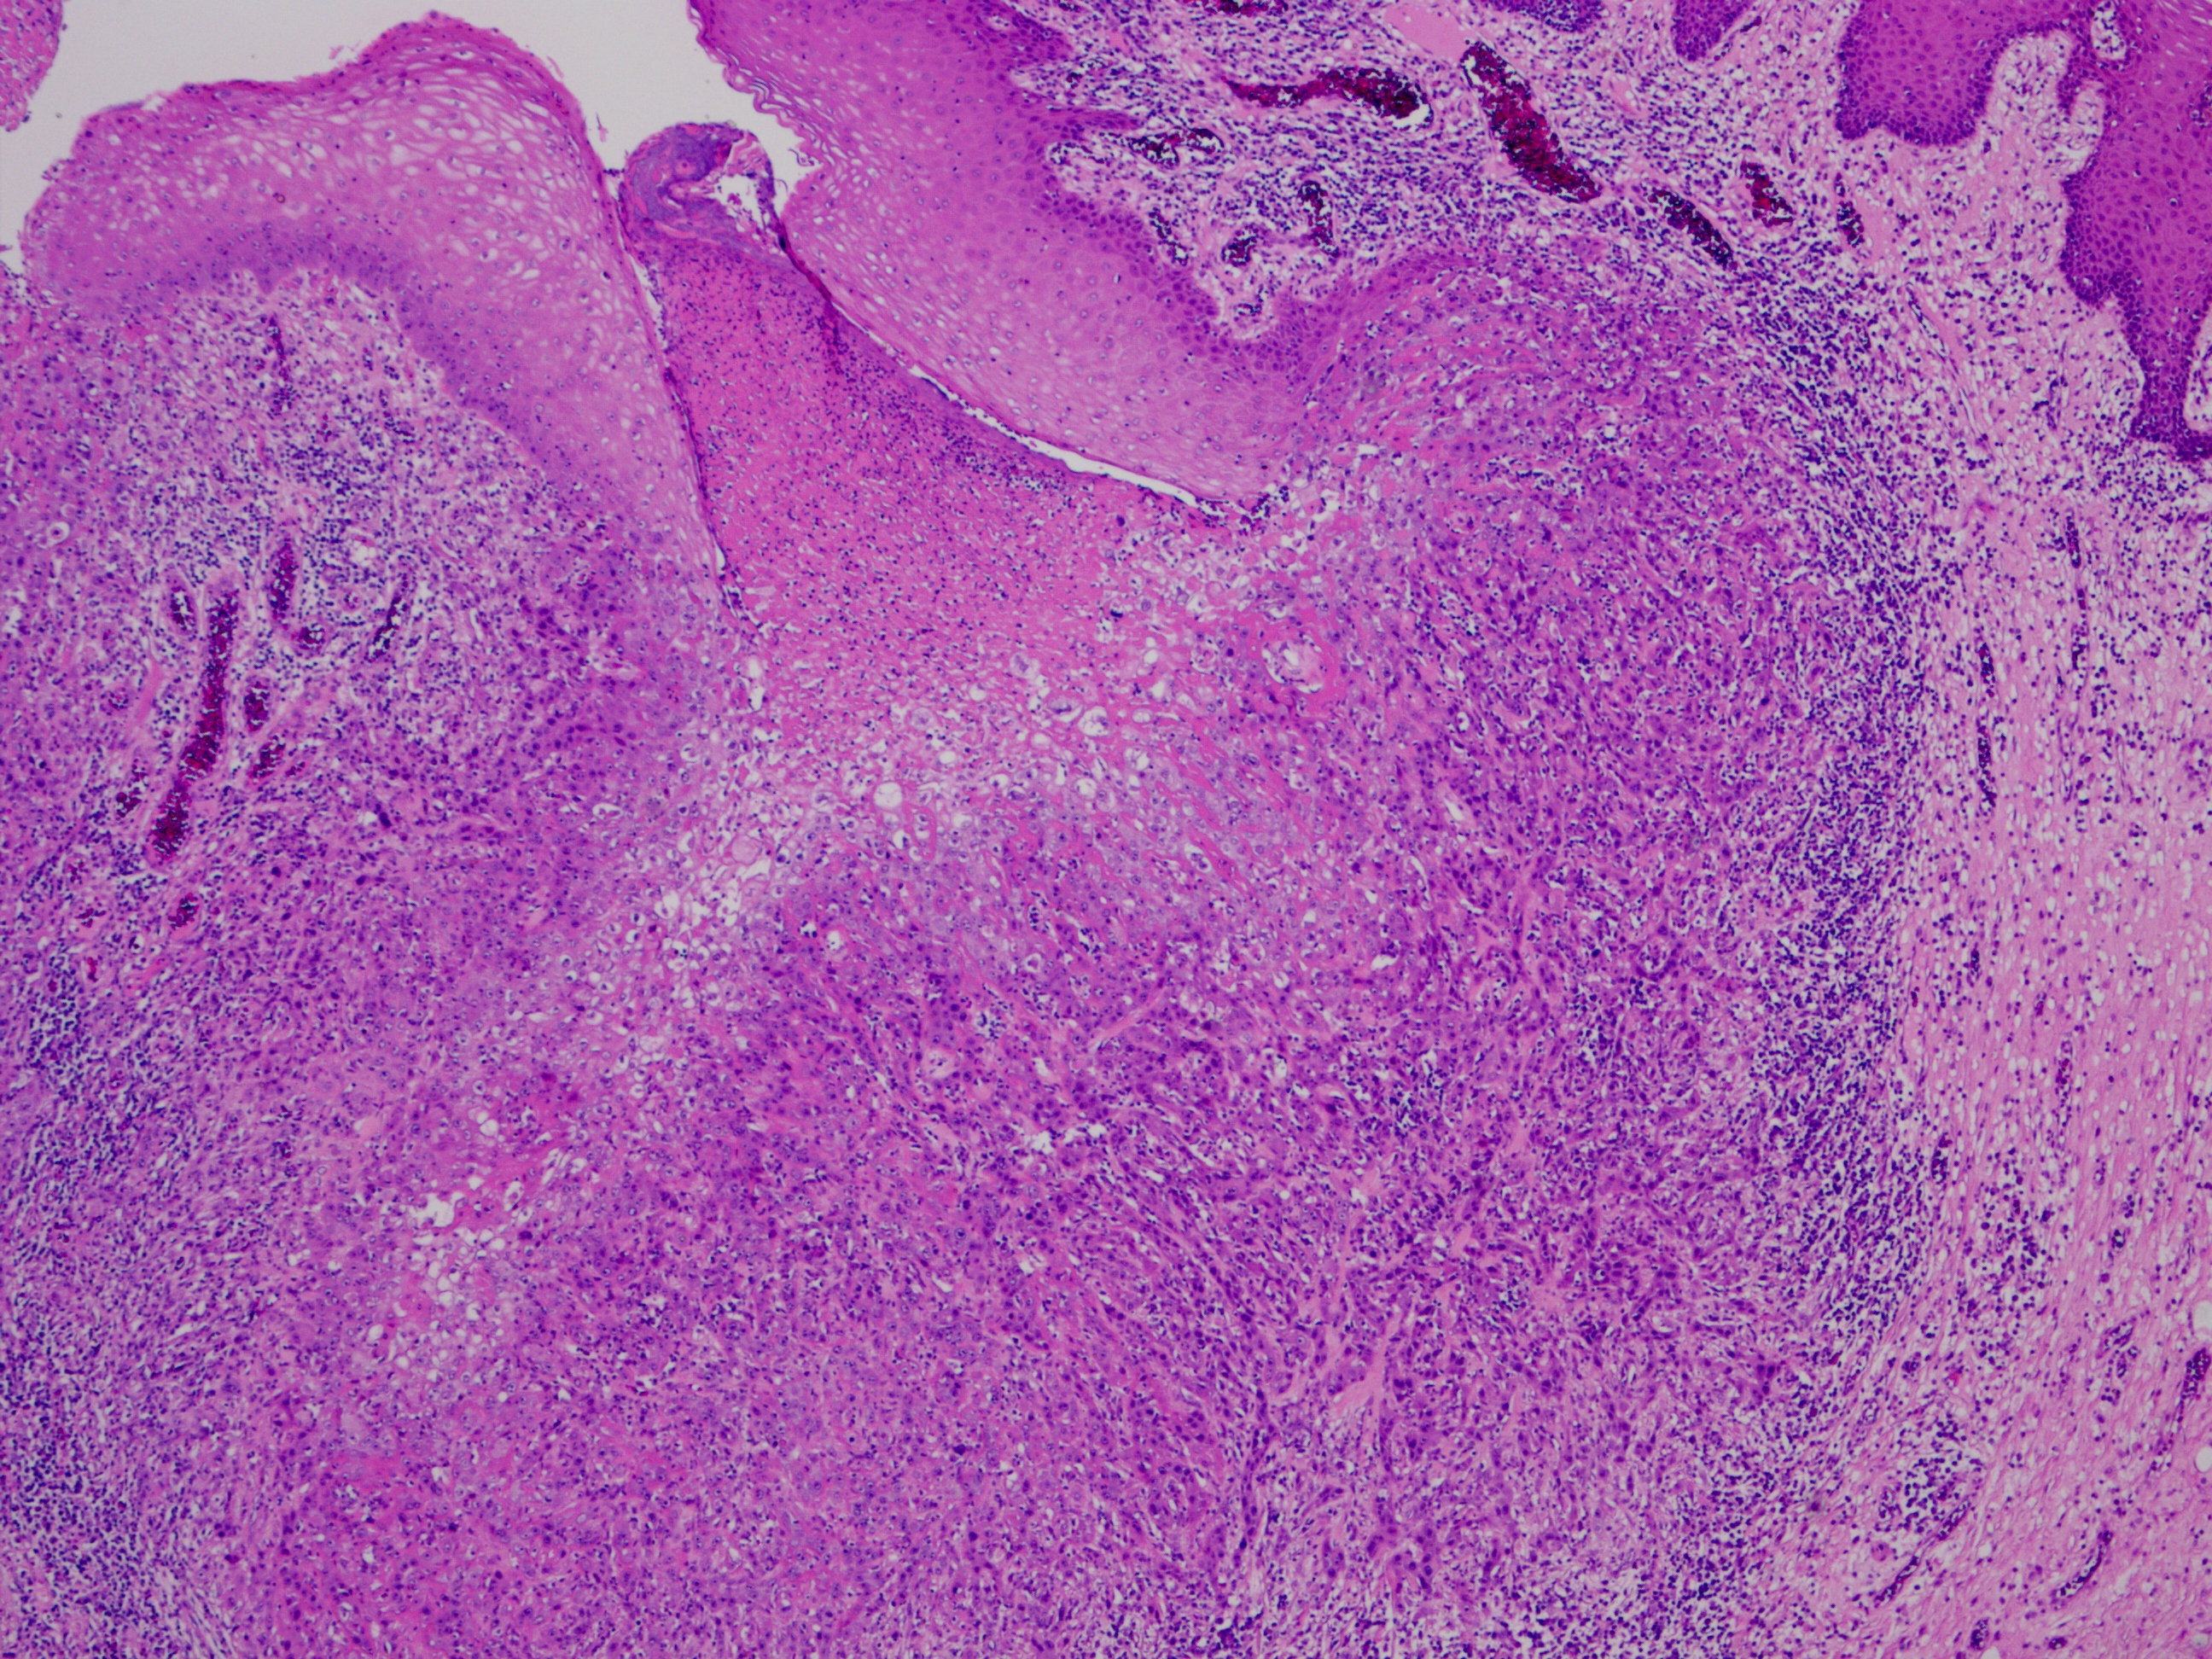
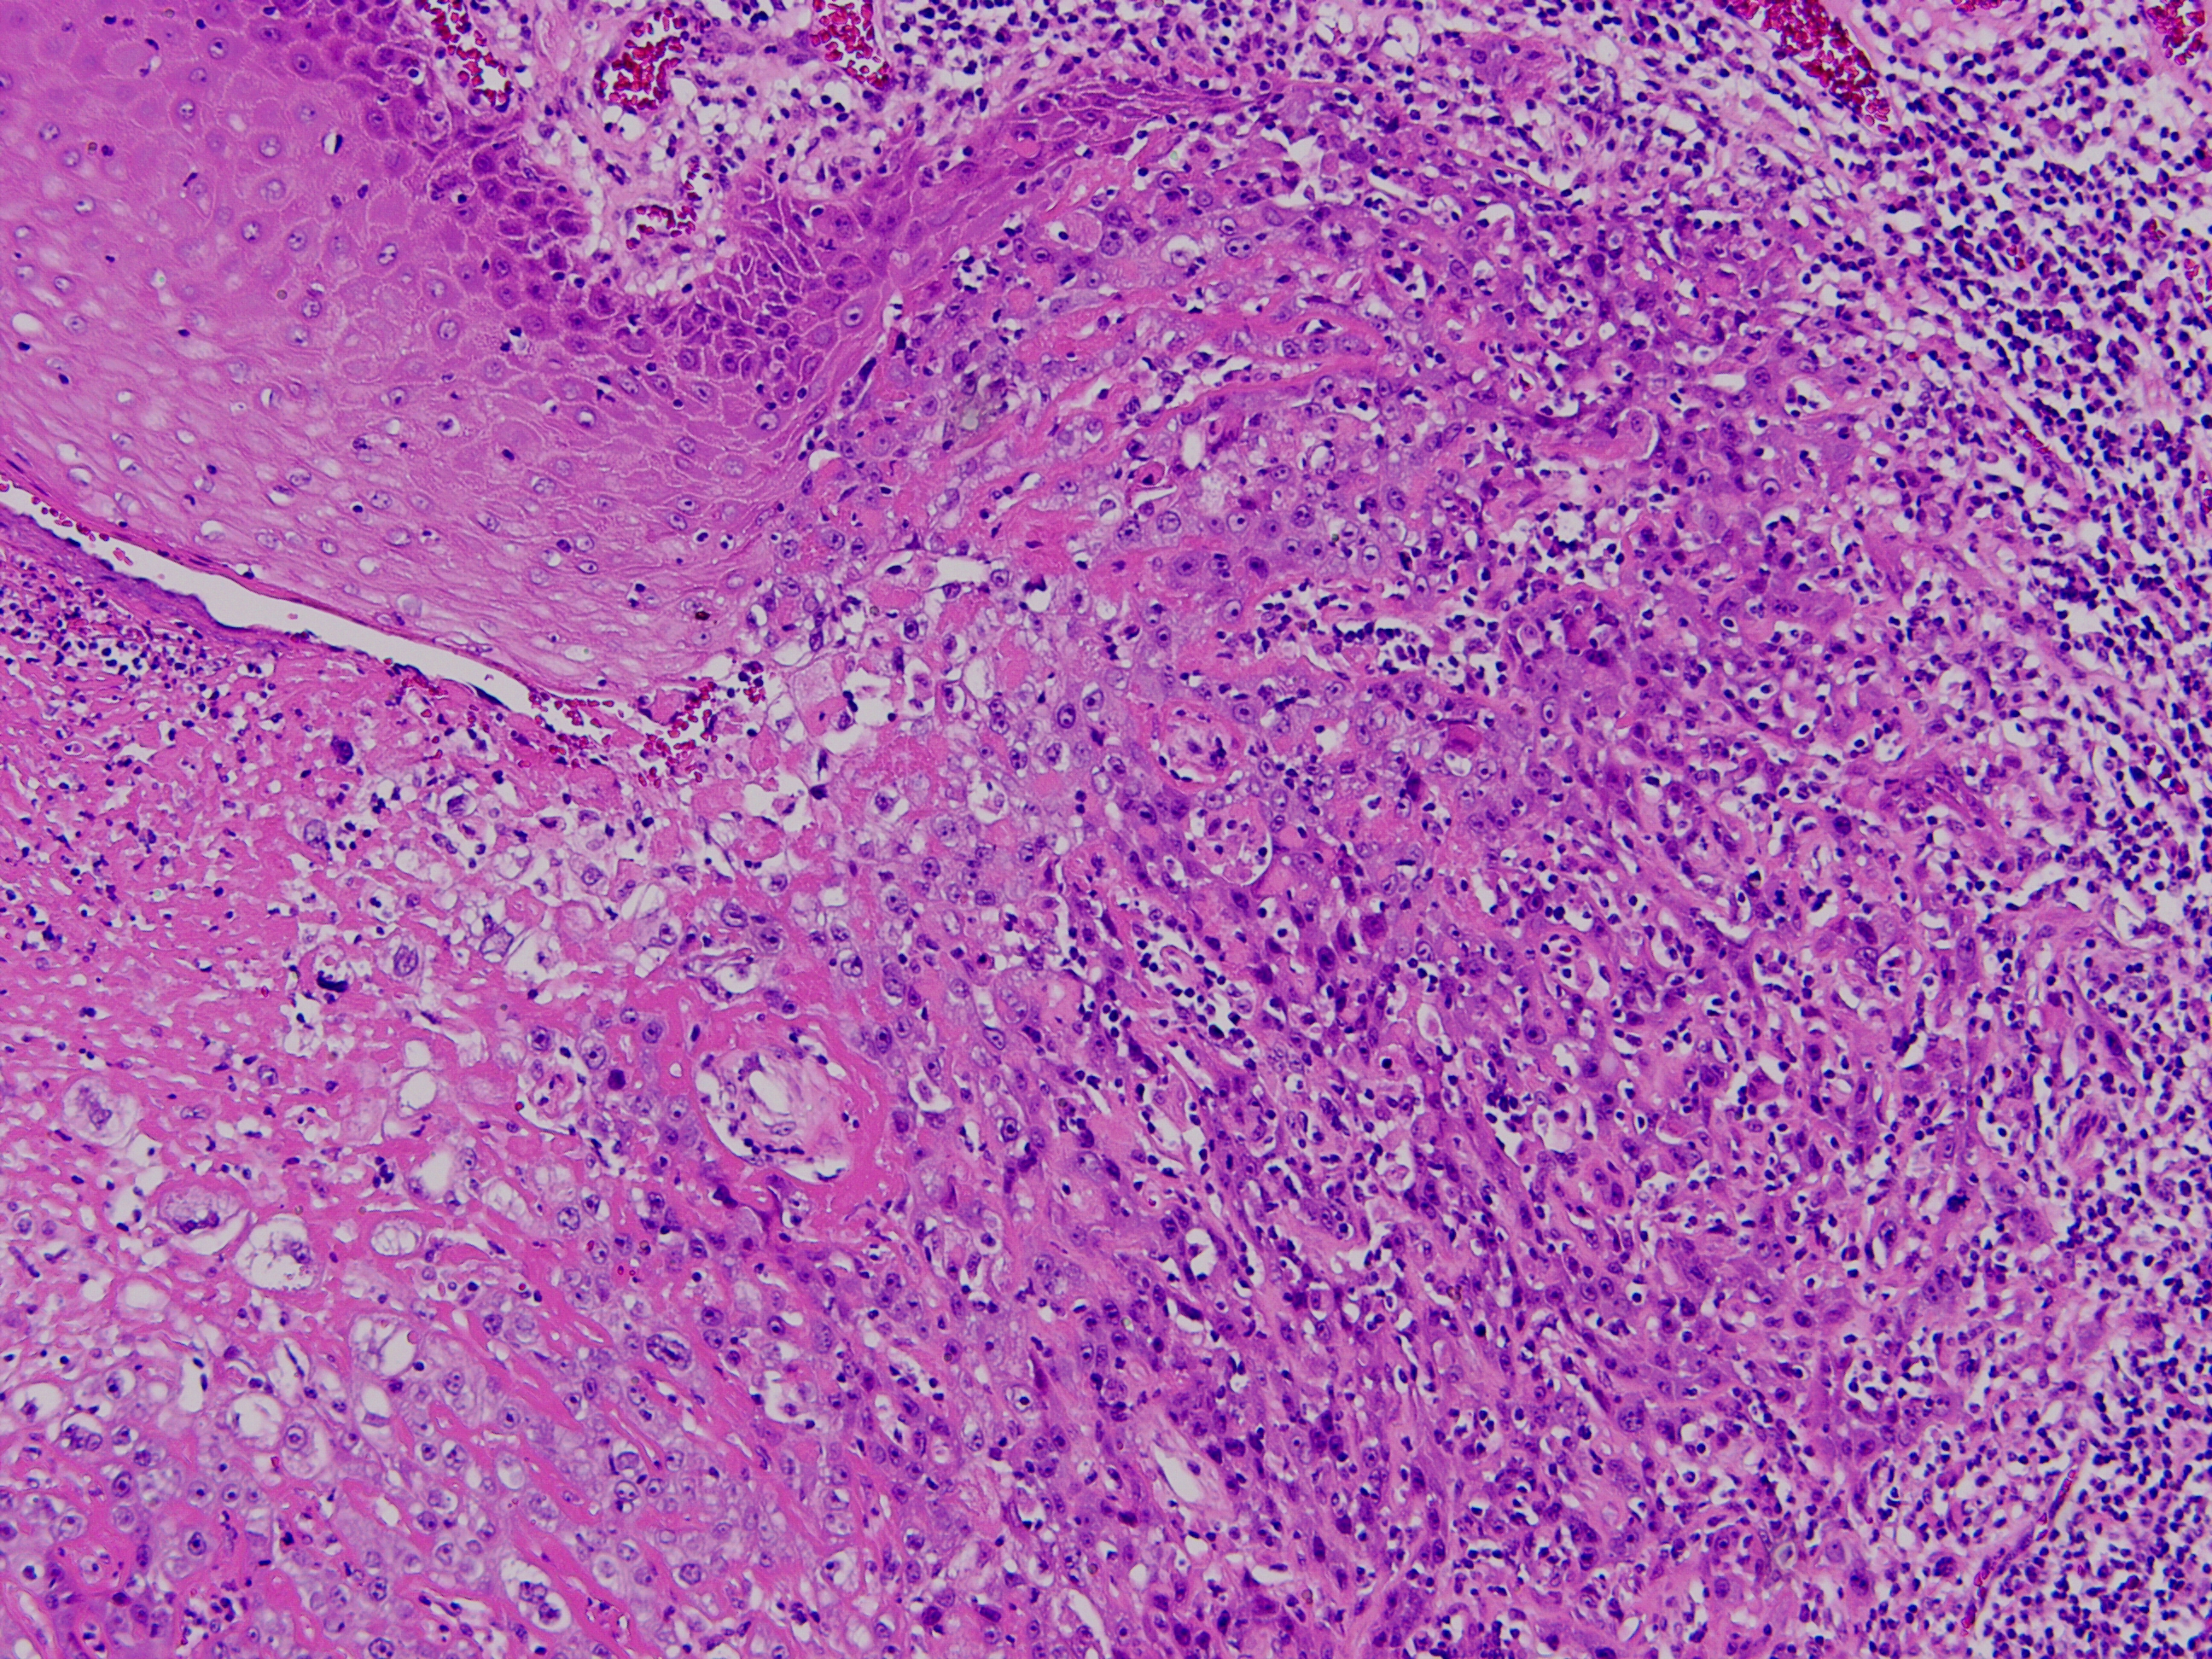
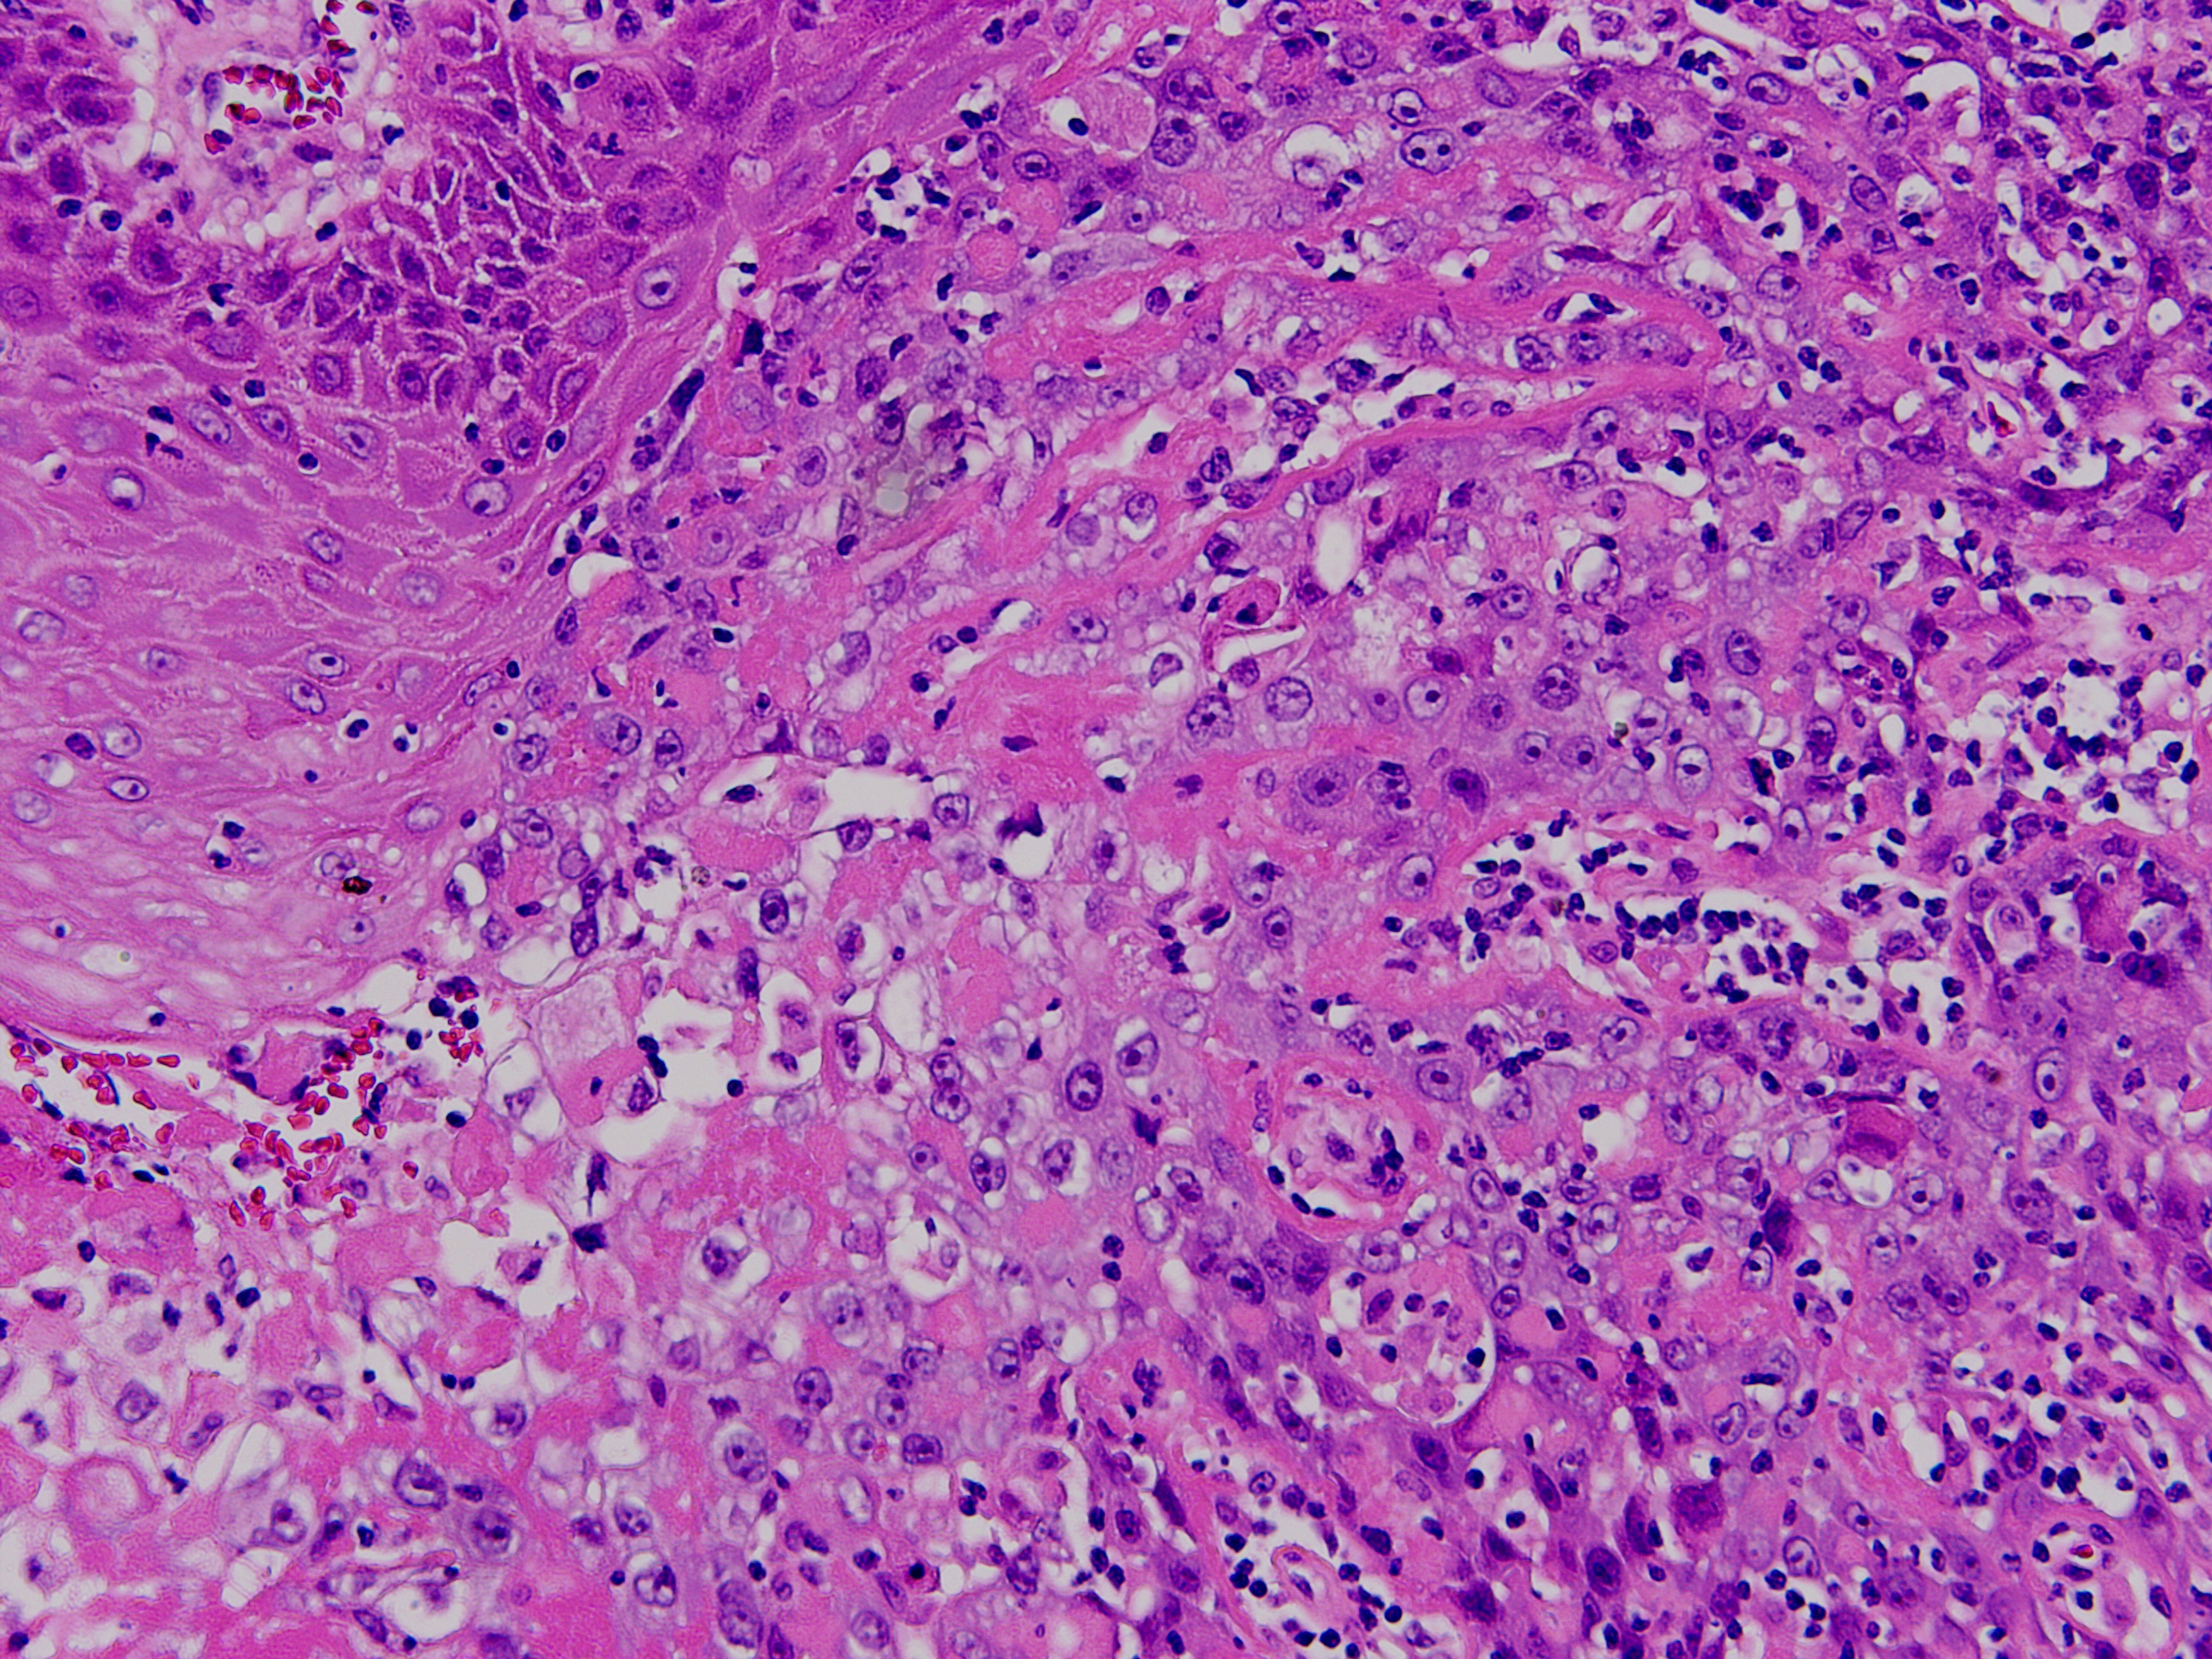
Hematoxylin and eosin section from the inner cheek, with the lesion photographed through the microscope with objectives of 4×, 10× and 20×, in that order.
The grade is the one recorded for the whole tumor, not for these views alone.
{"diagnosis": "squamous cell carcinoma", "differentiation": "poorly differentiated"}